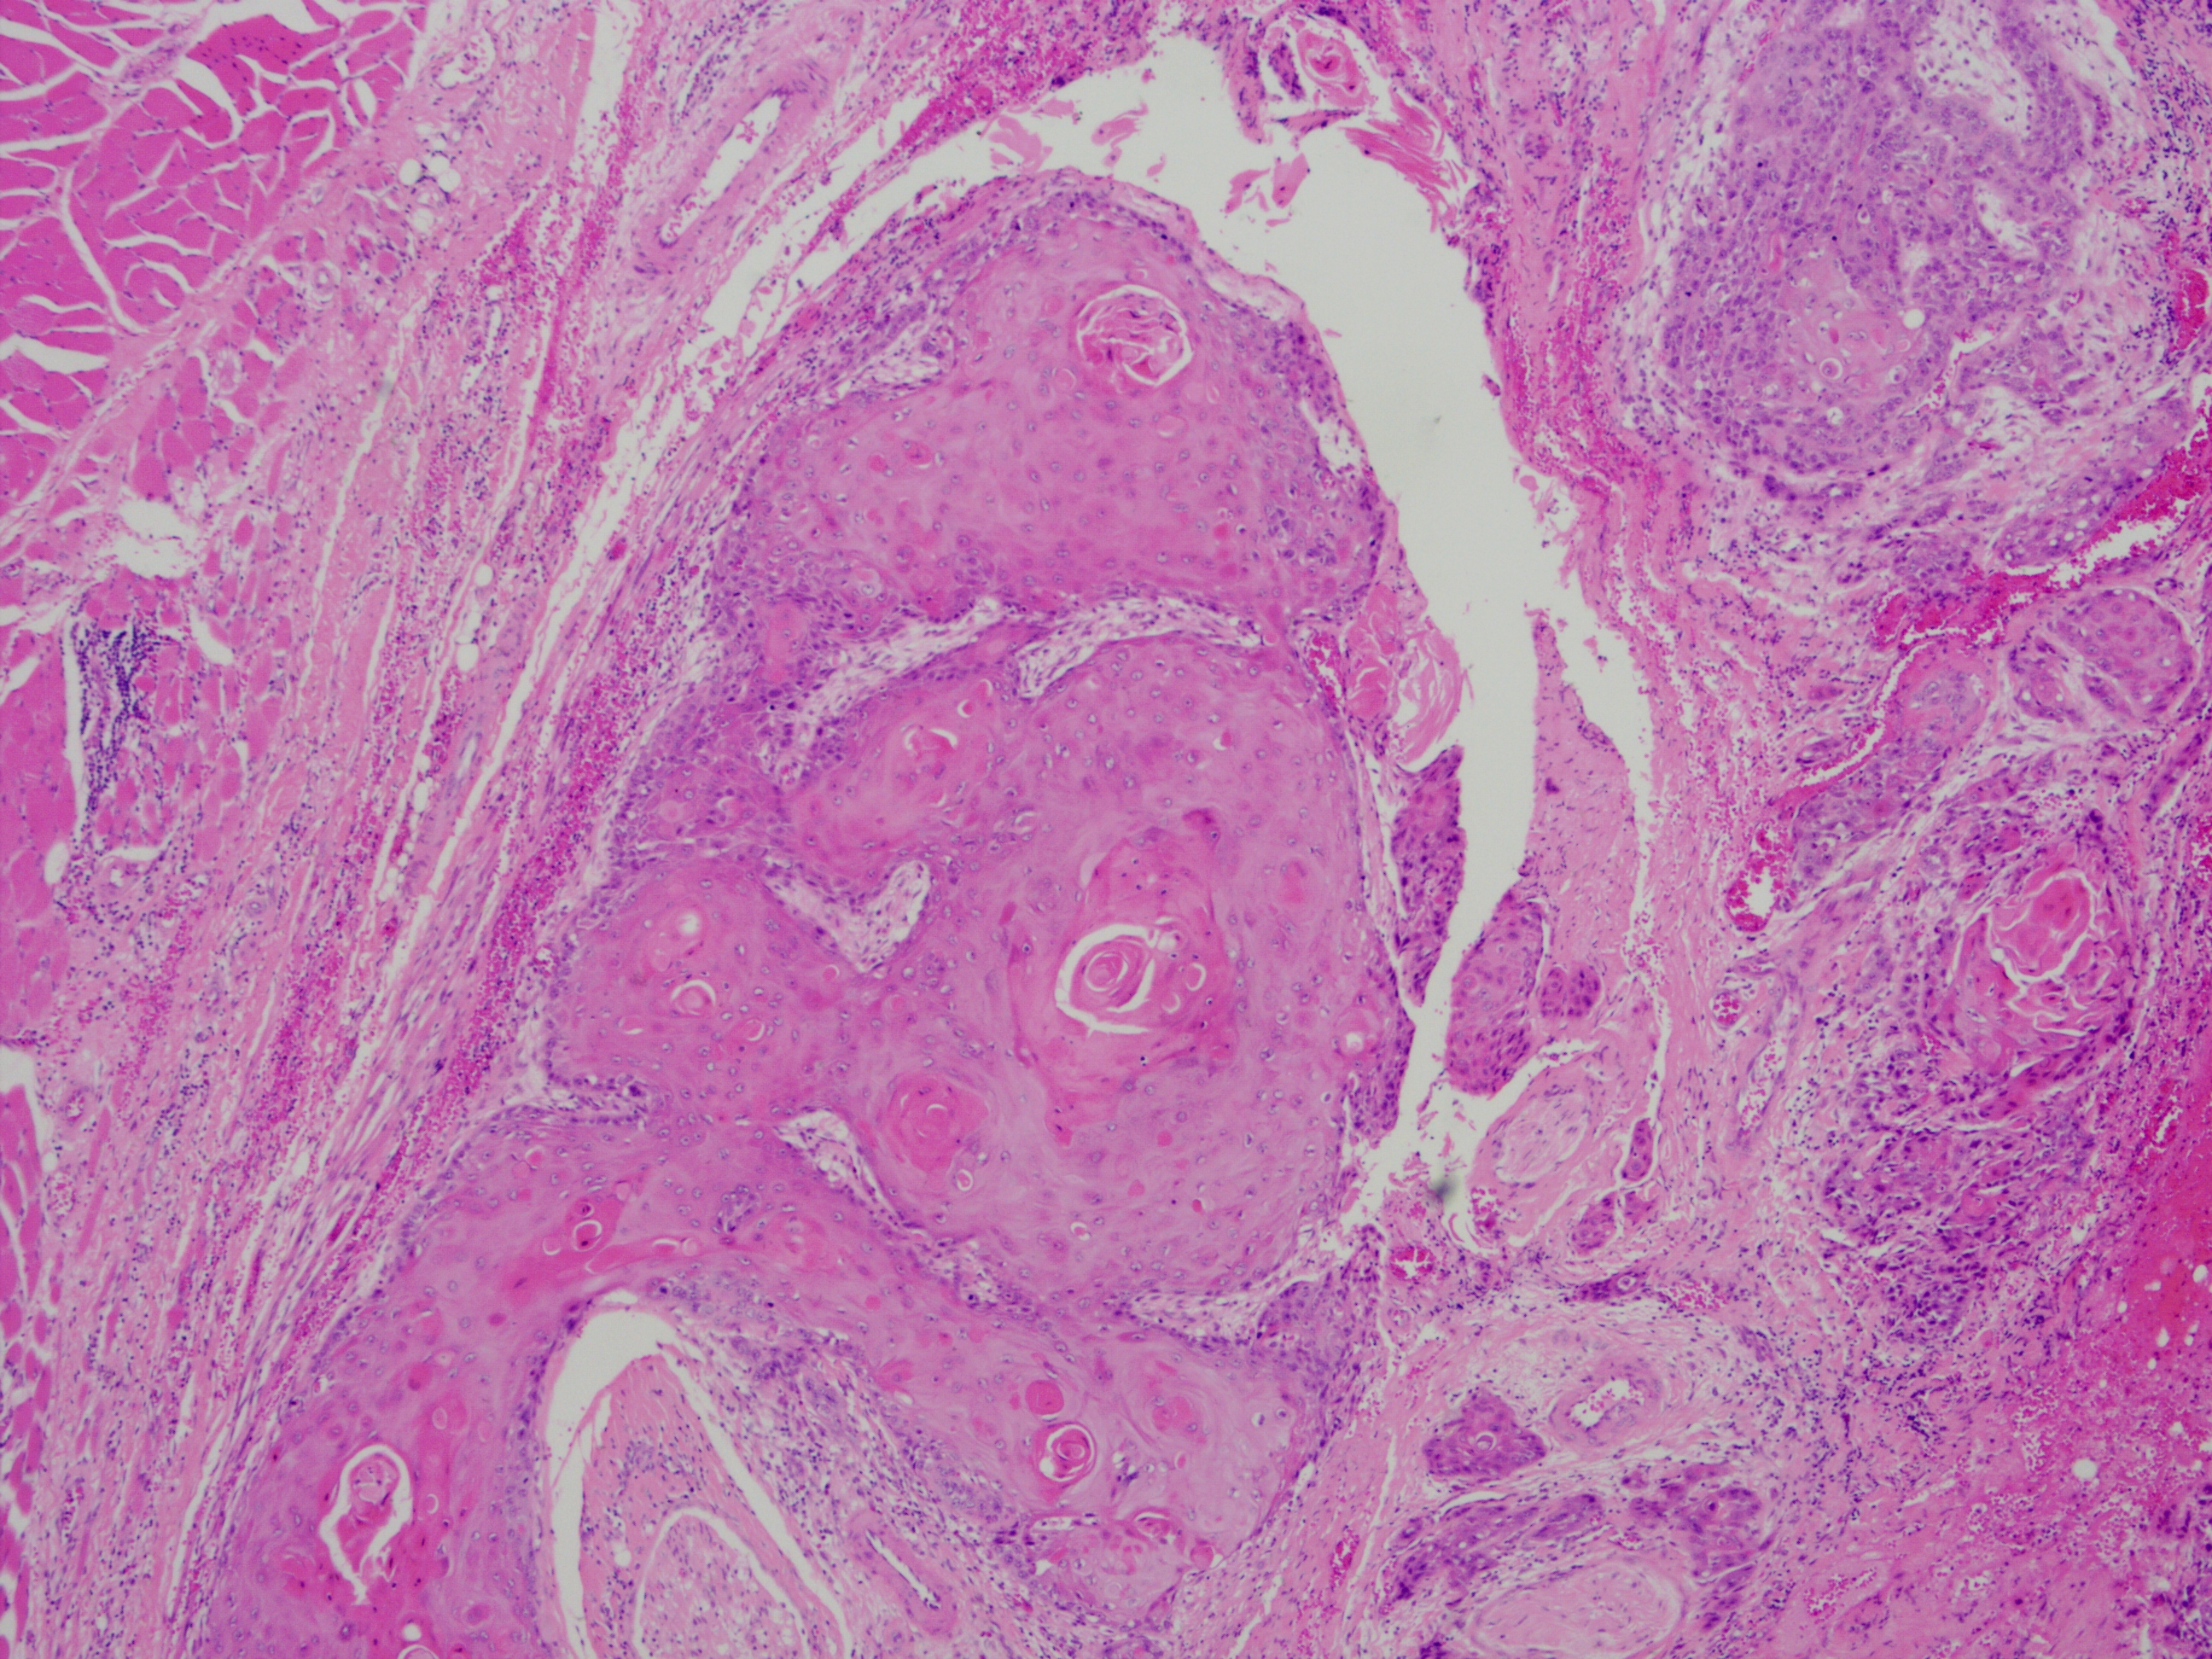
Above: 4× objective.
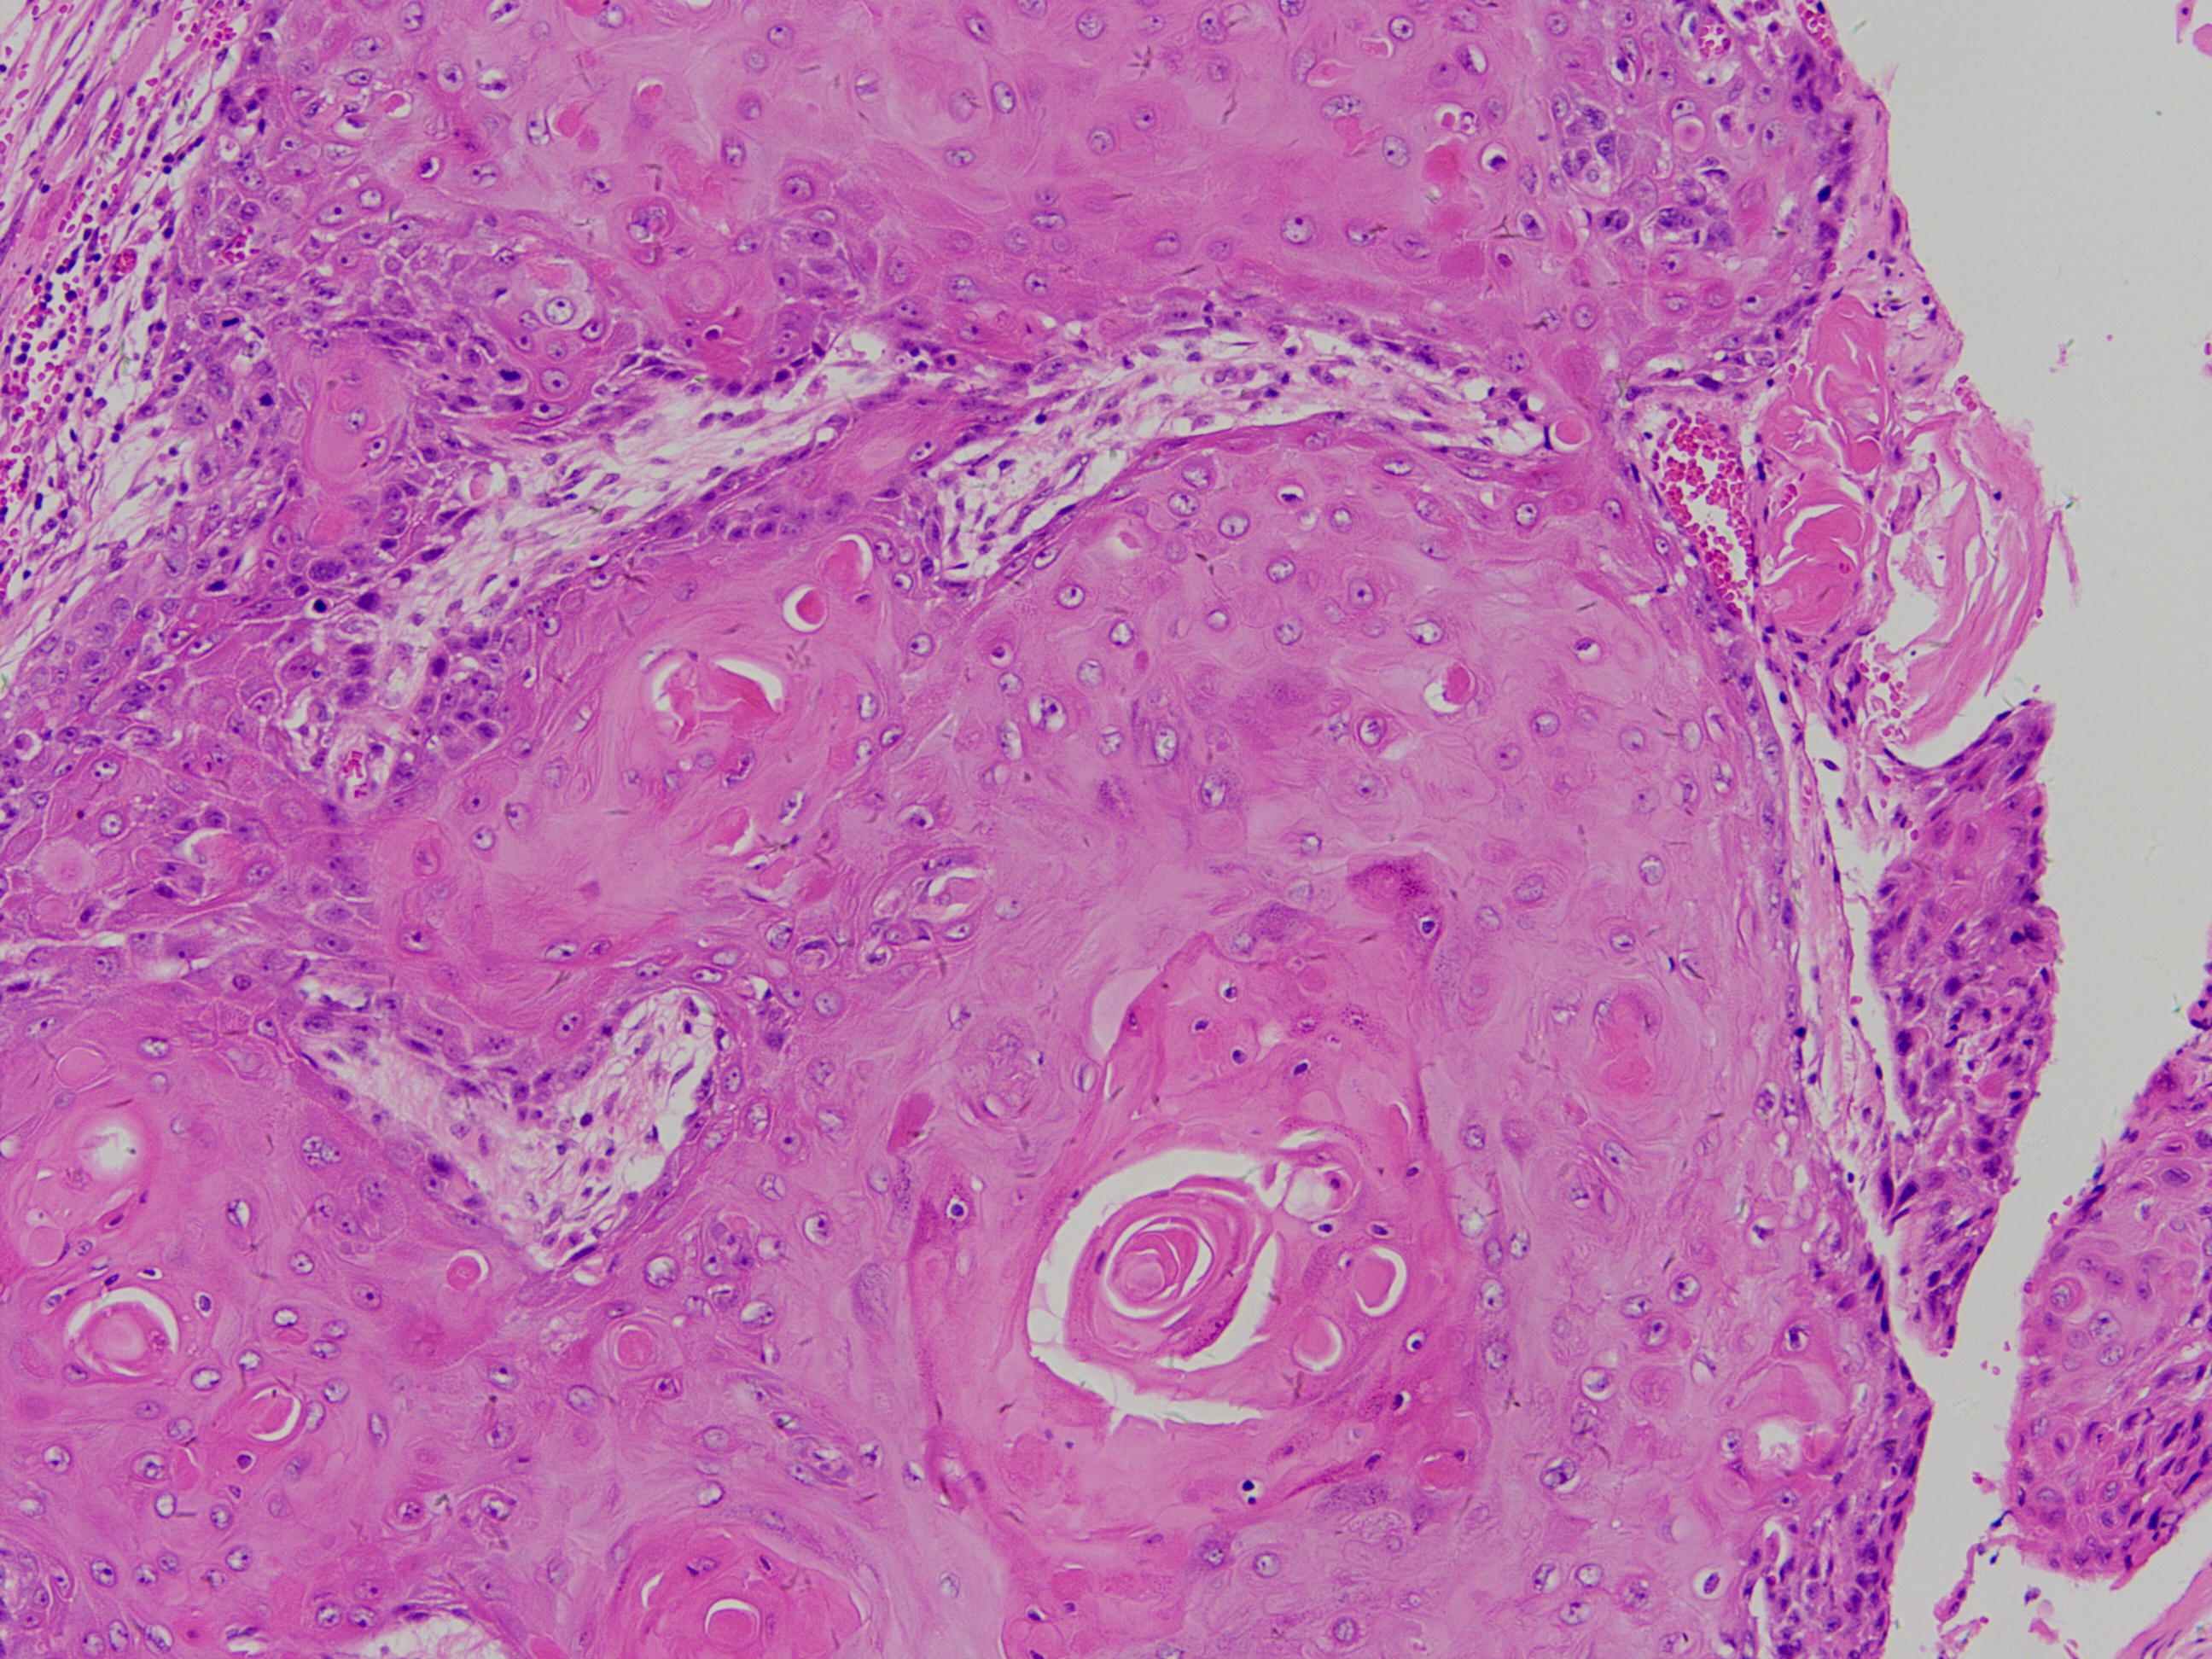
Above: 10× objective.
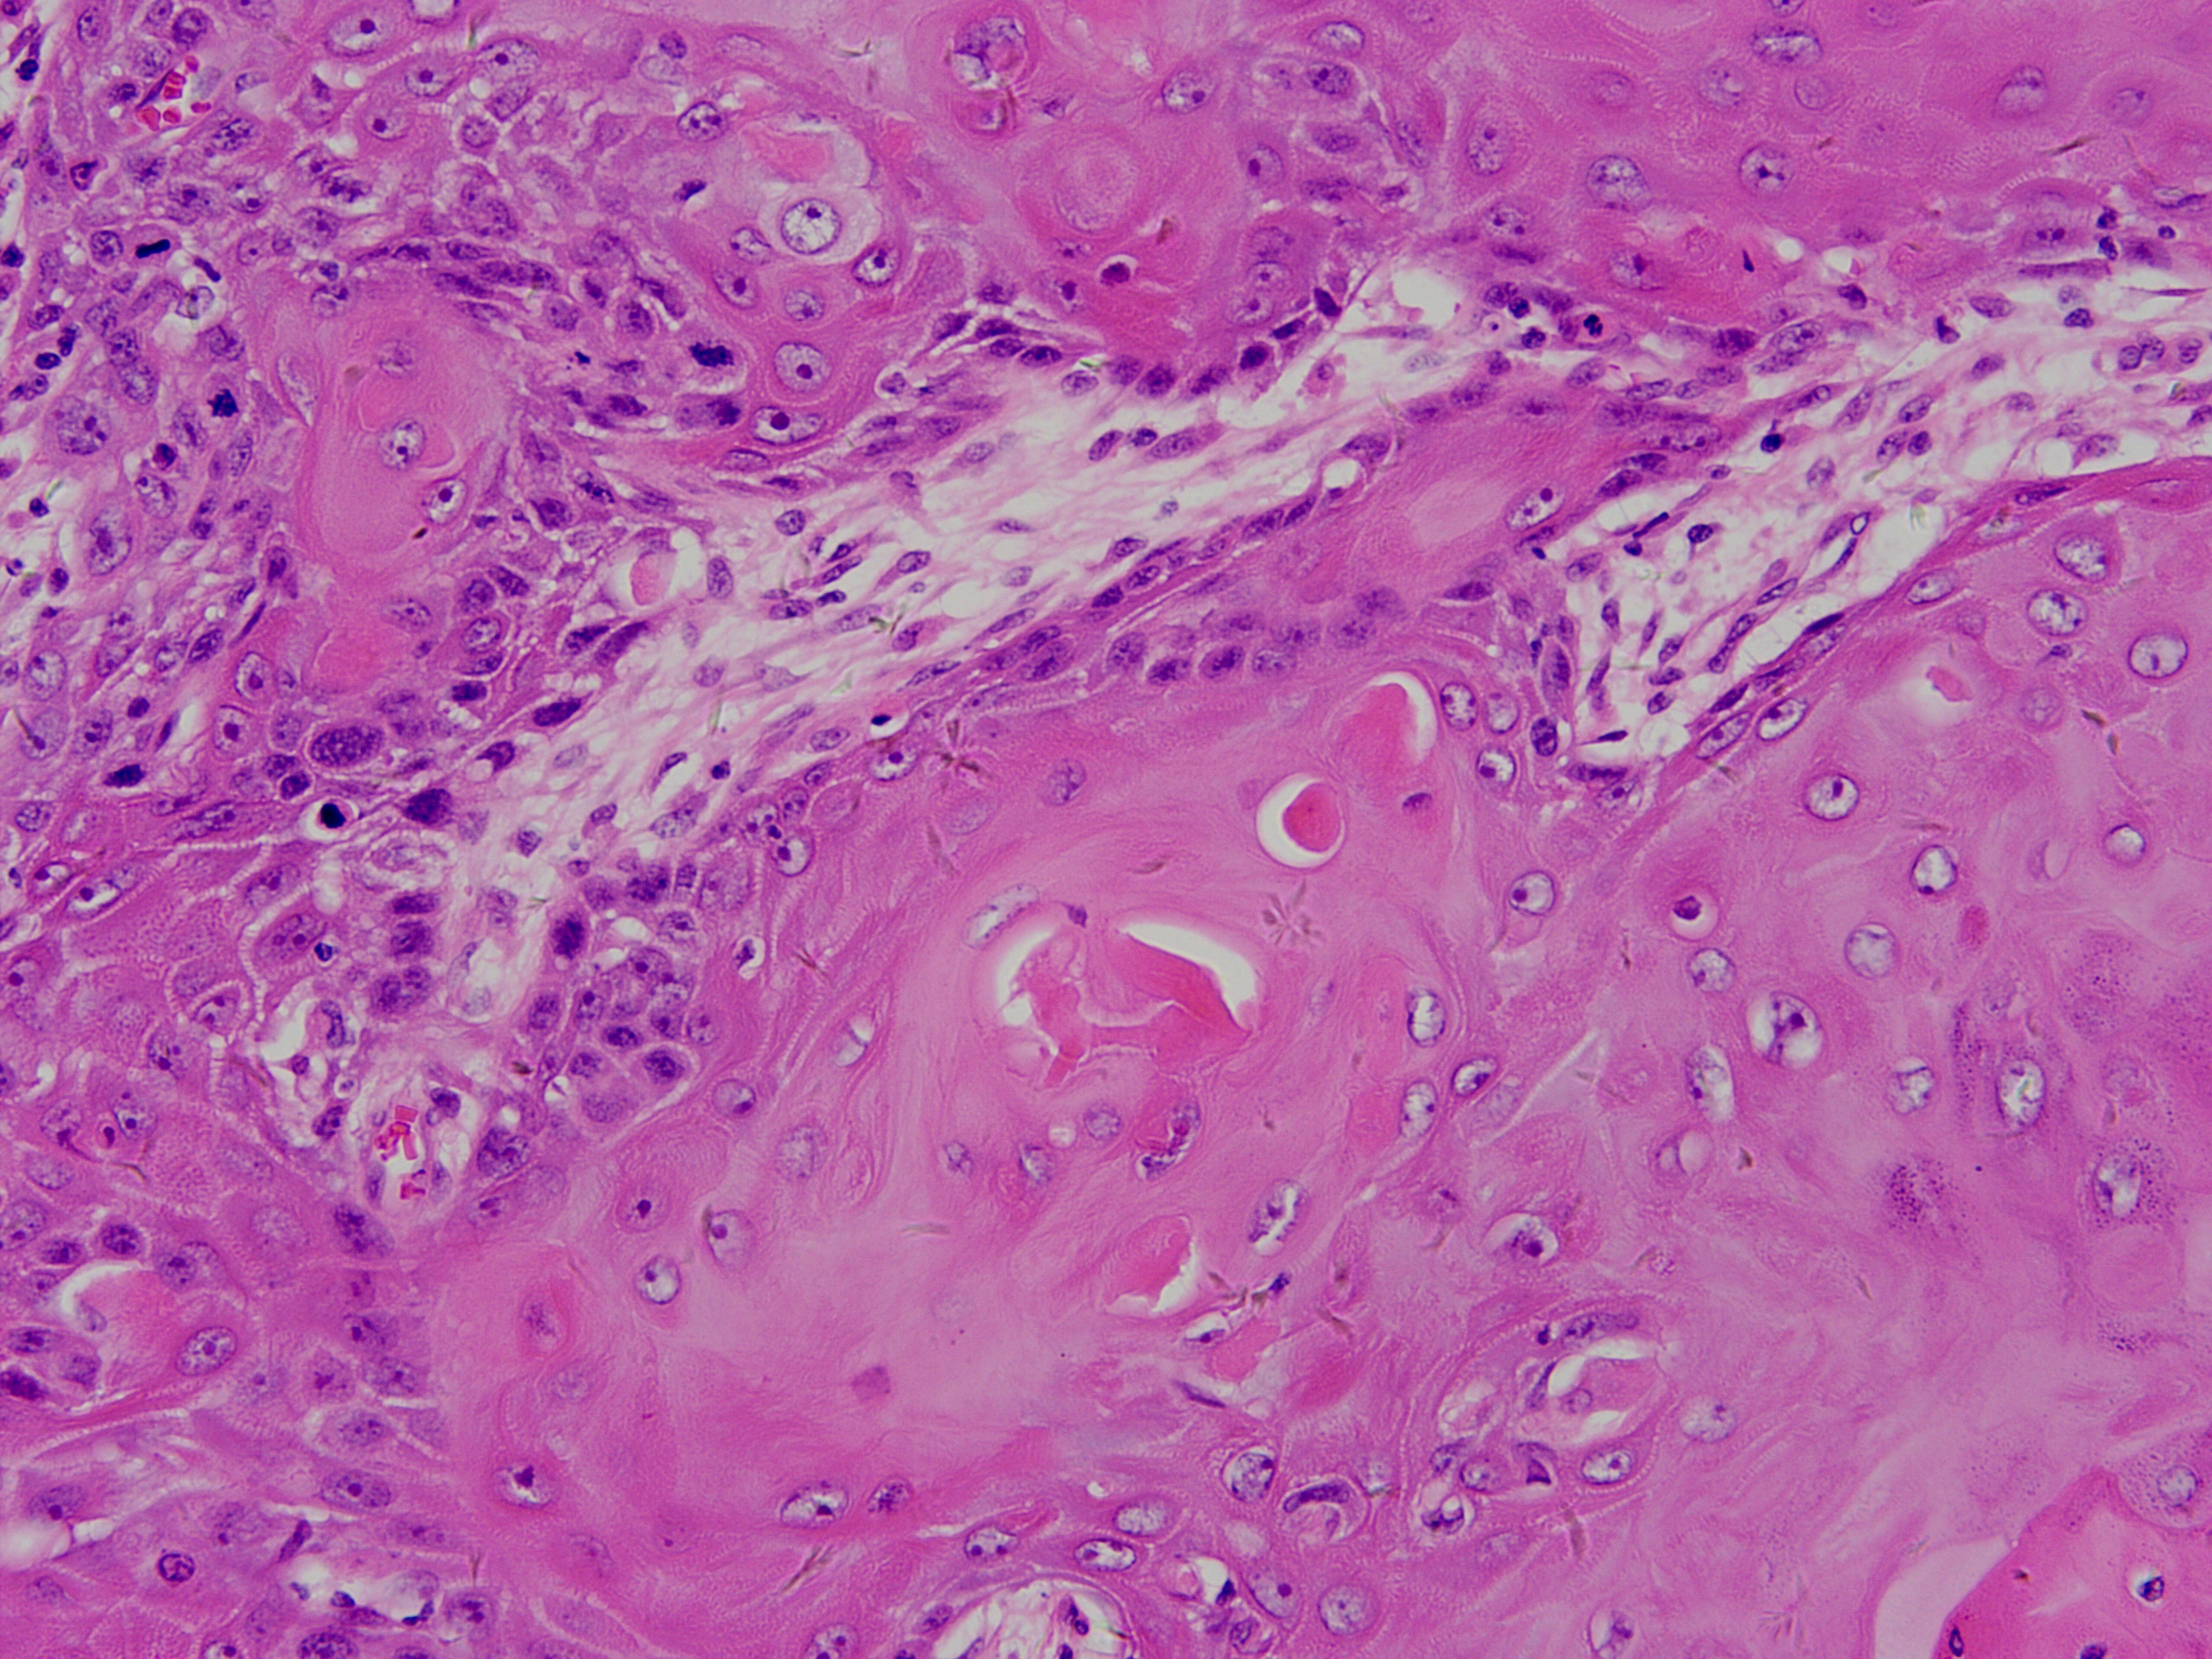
Above: 20× objective.
Paraffin section from the gingiva or jaw, H&E: three microscope photos from the central part of the tumor.
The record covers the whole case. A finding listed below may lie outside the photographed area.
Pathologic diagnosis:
Oral squamous cell carcinoma, well differentiated.
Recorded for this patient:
Recorded findings include regional lymph node metastasis. The record shows no vascular invasion or perineural invasion (PNI). The surgical margin was negative.